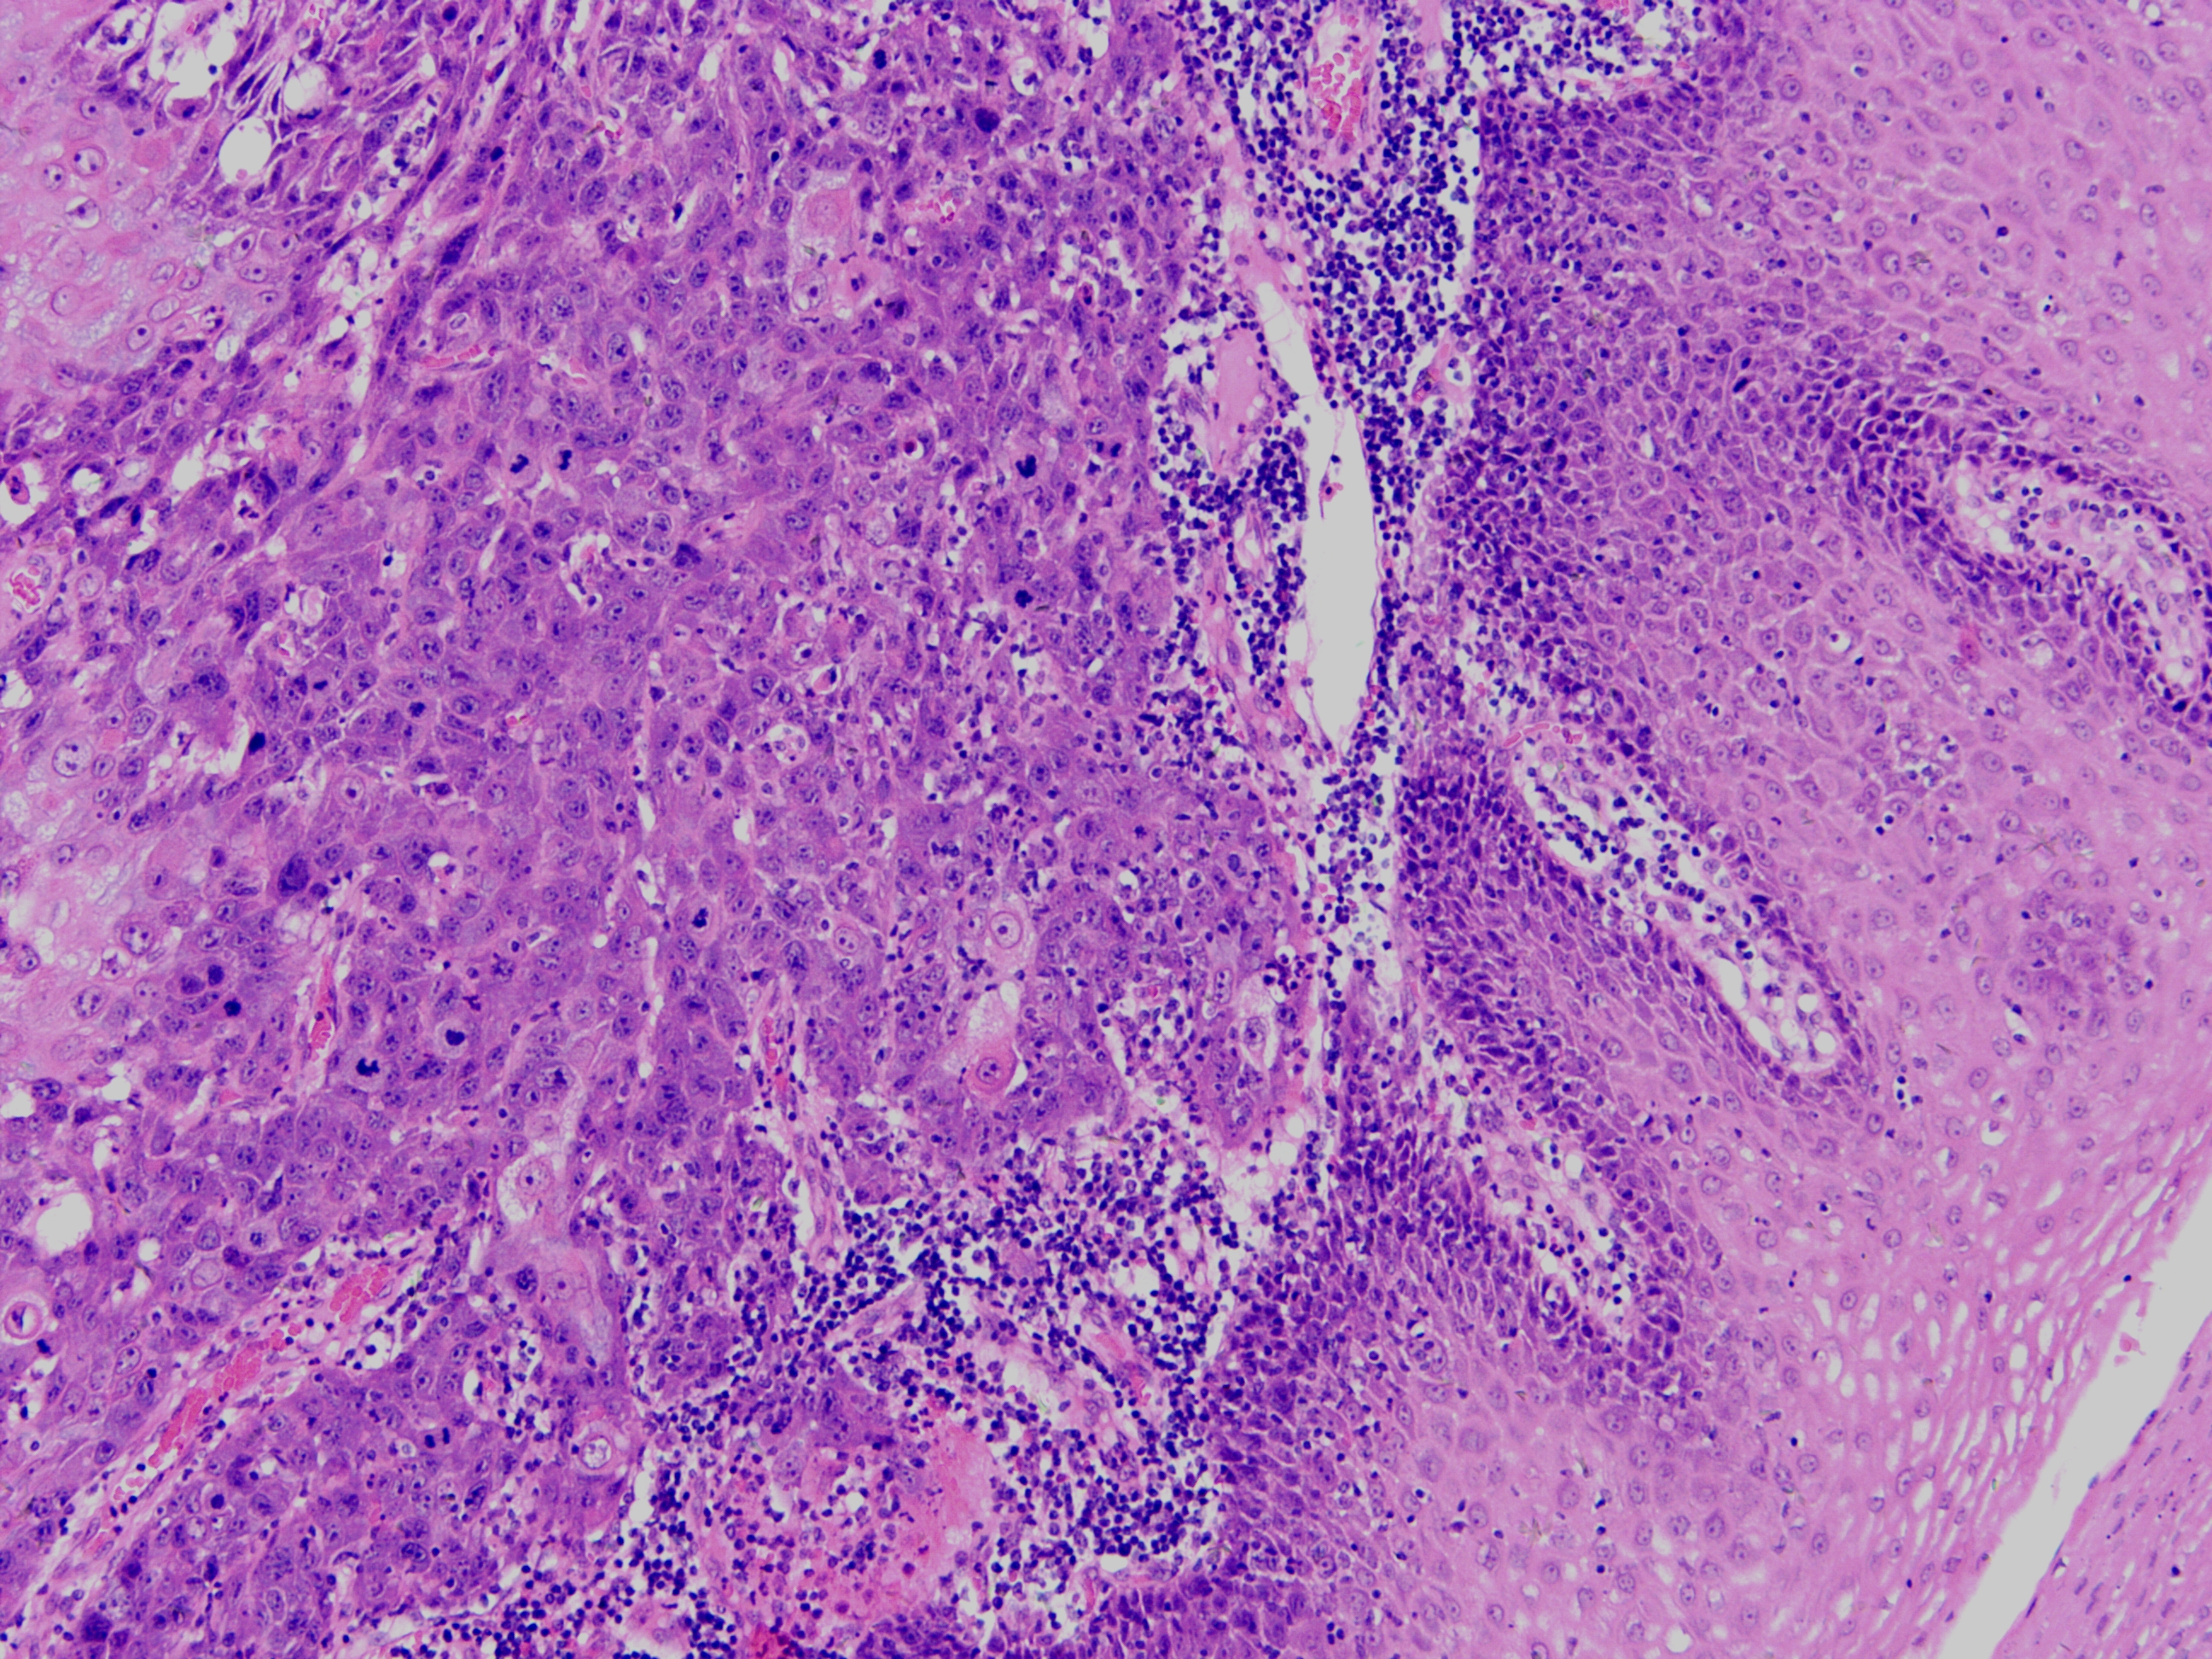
(H&E, 10× objective)
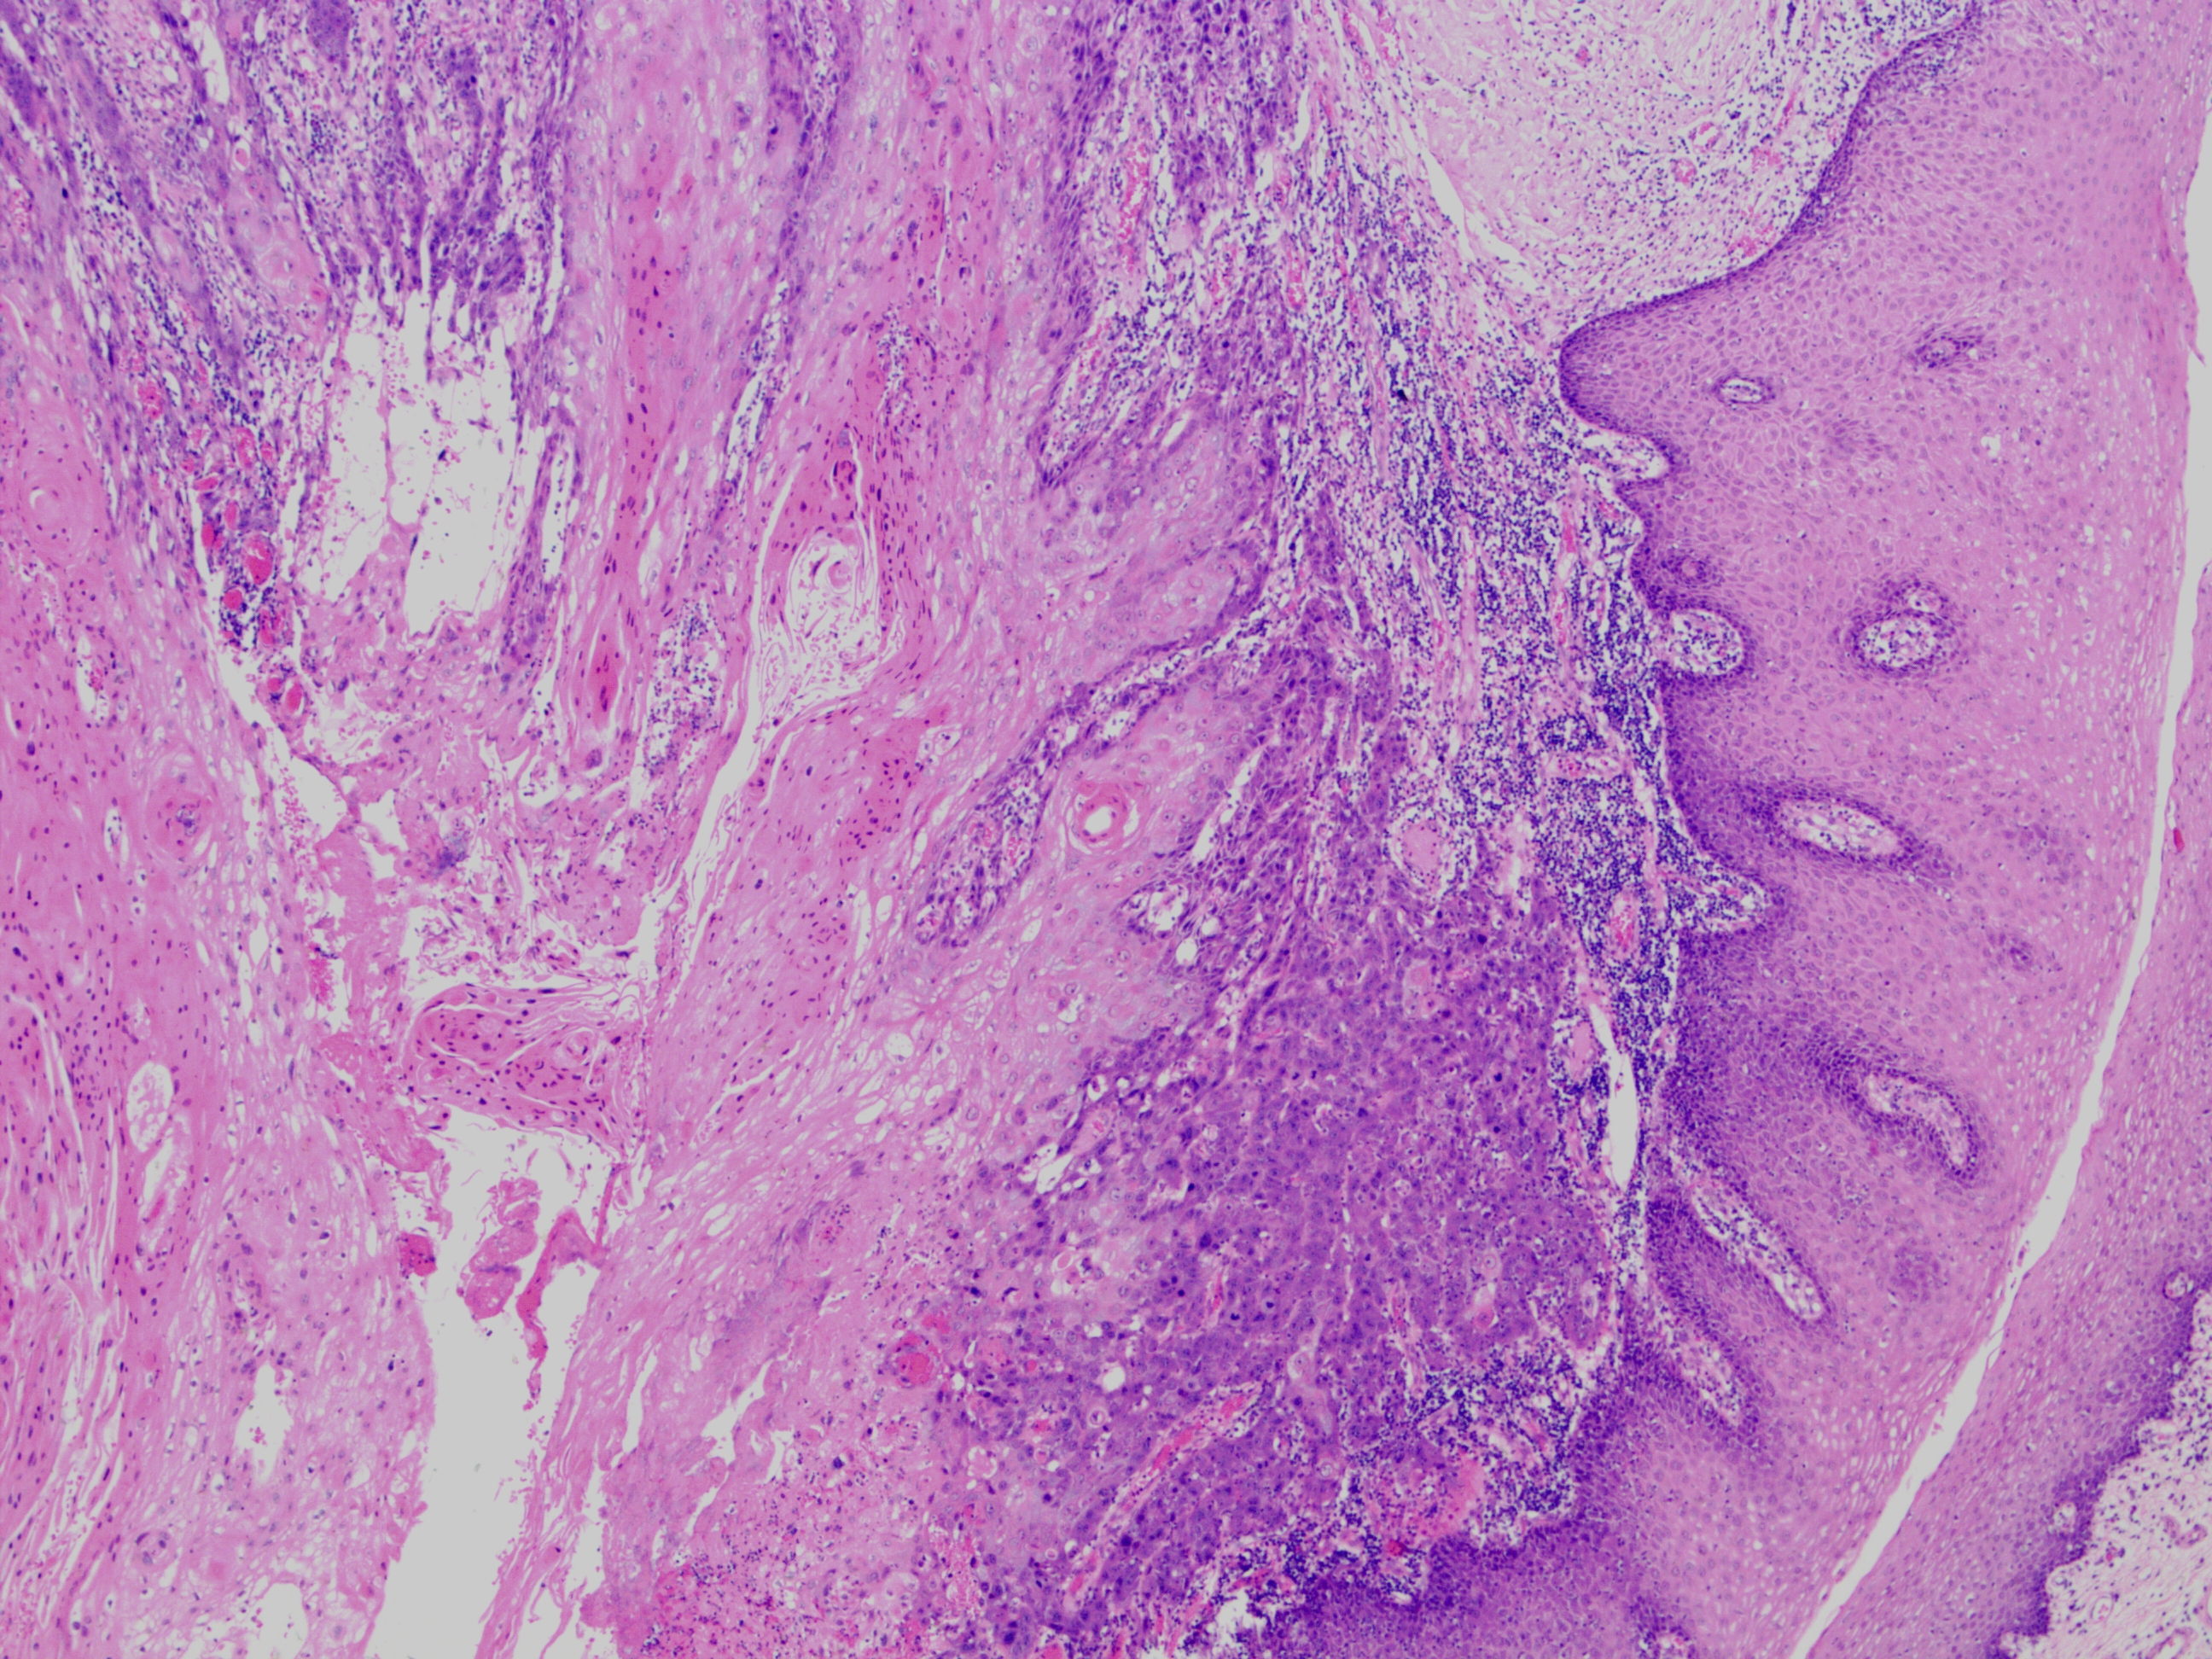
(H&E, 4× objective)
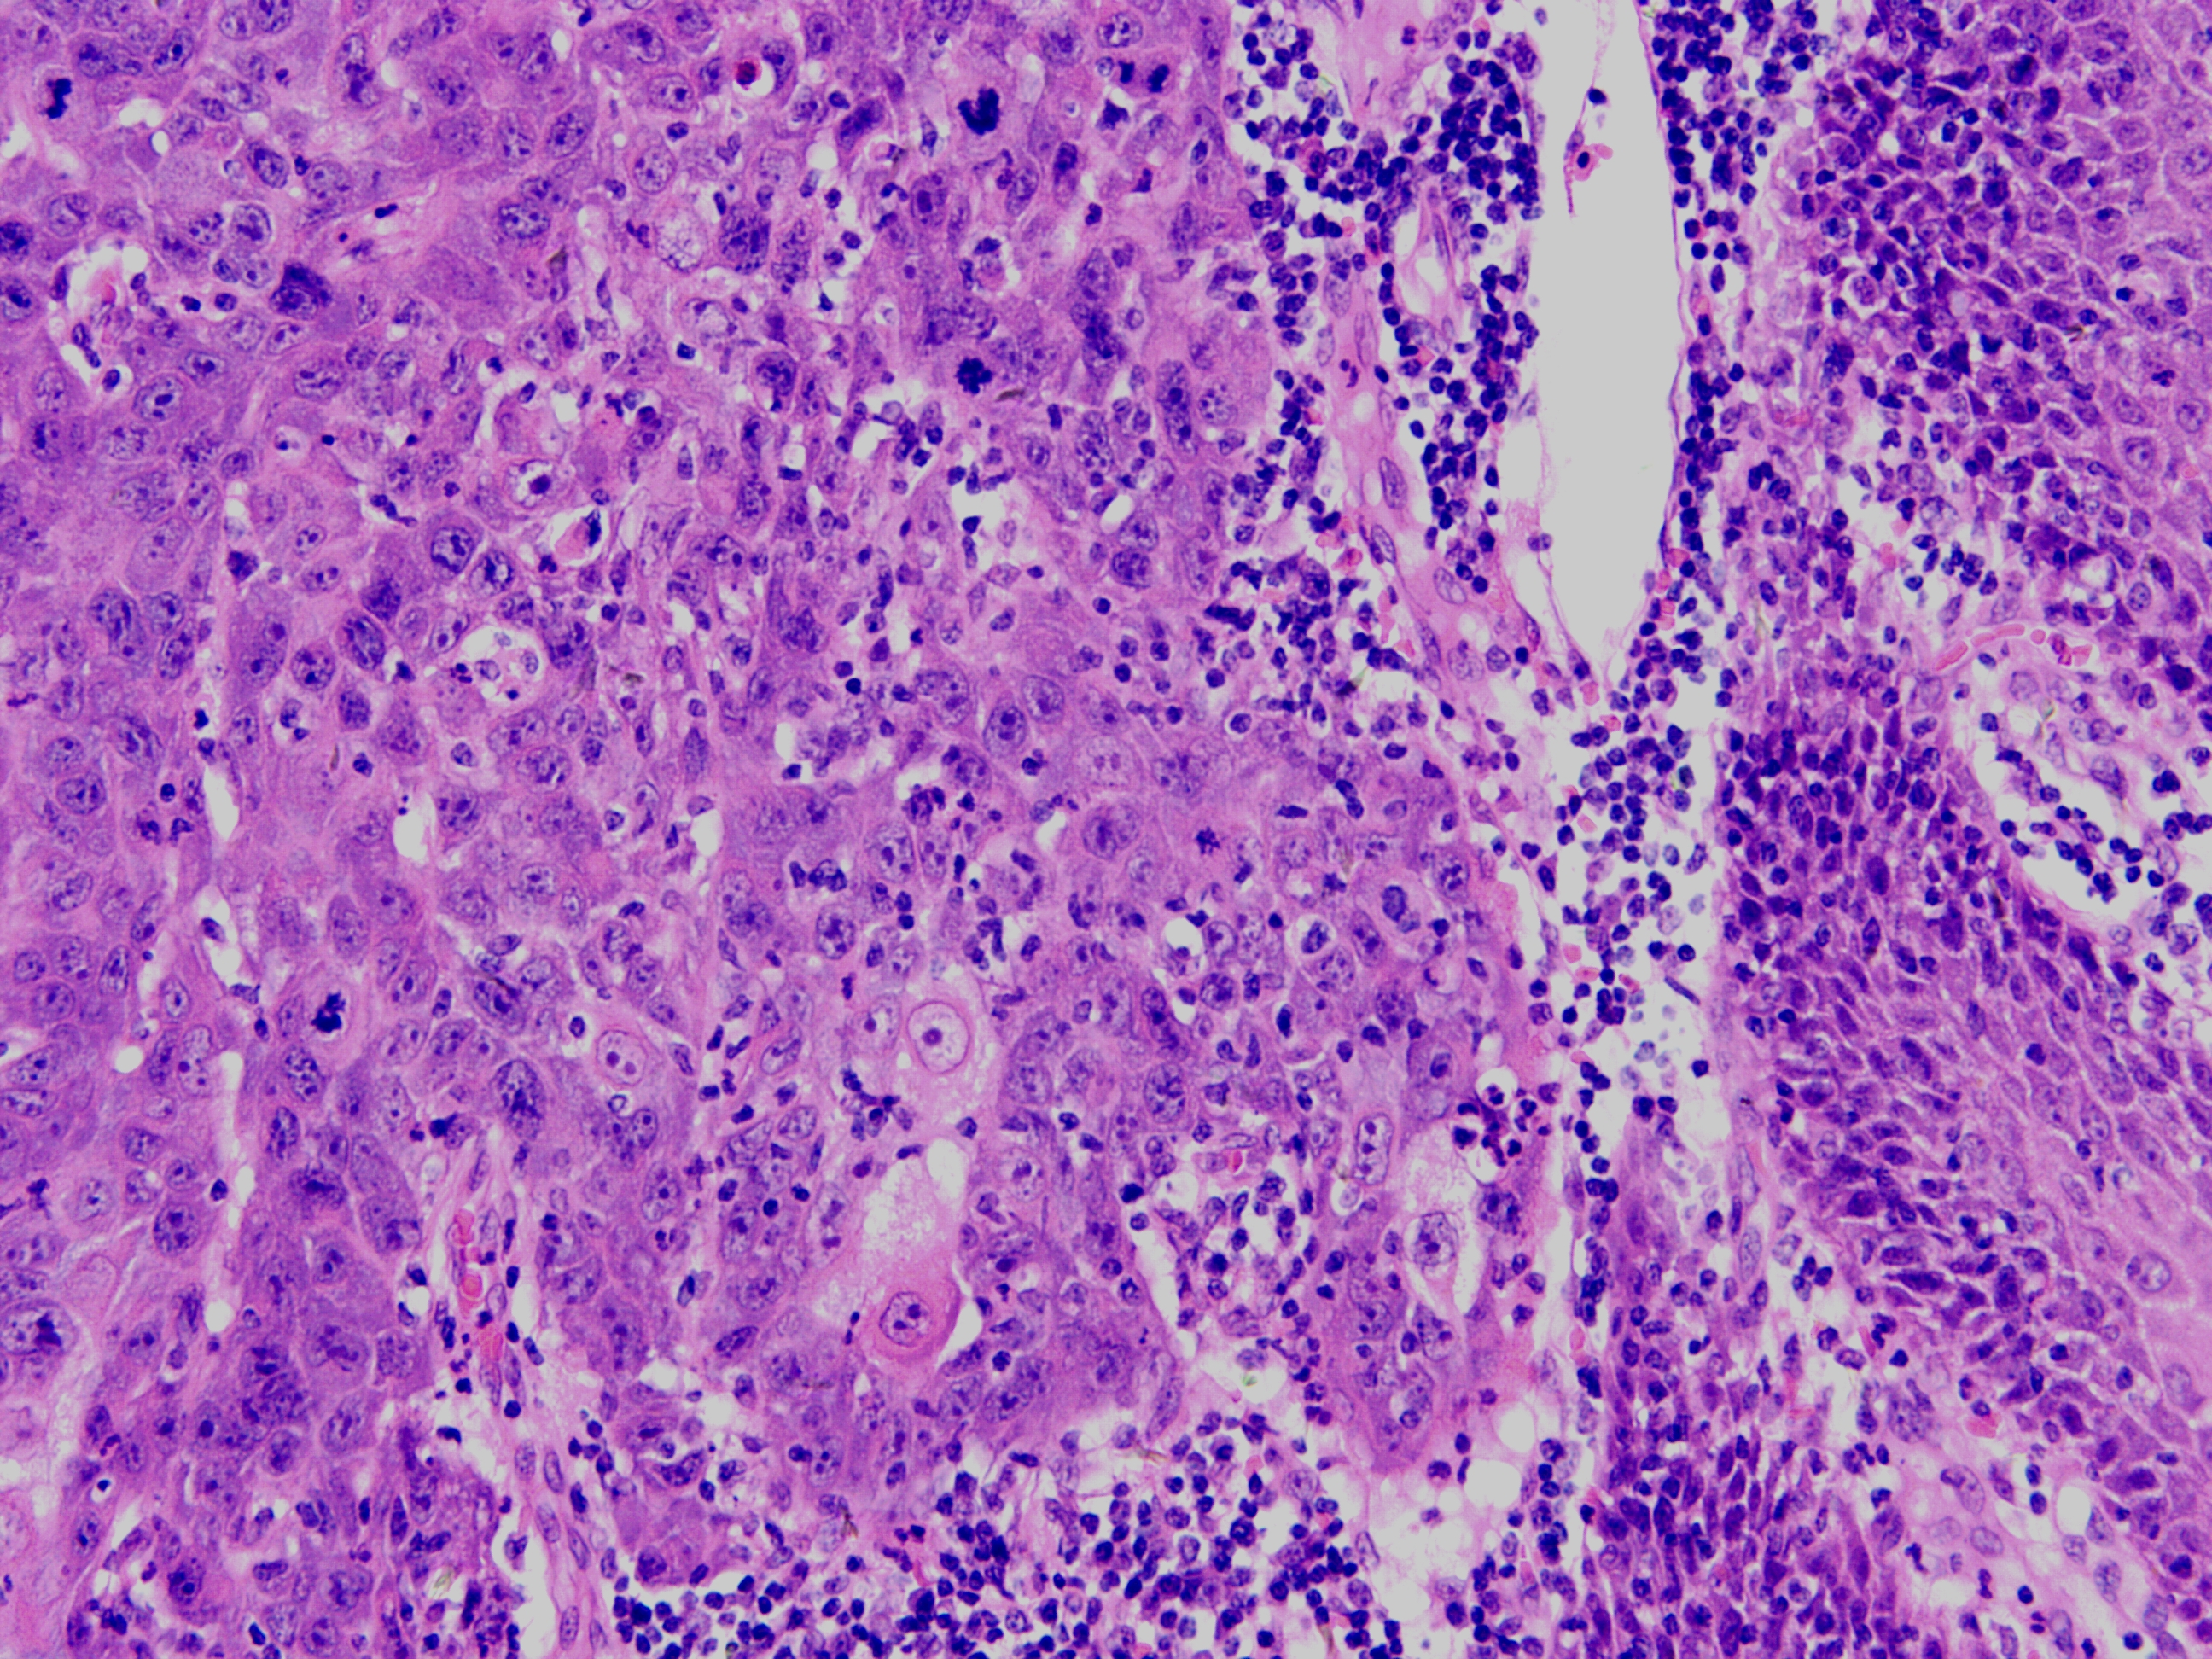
(H&E, 20× objective)
Hematoxylin and eosin section from the gingiva or jaw, with the tumor photographed through the microscope.
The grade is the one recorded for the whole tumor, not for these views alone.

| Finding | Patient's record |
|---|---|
| Diagnosis | oral squamous cell carcinoma |
| Tumor differentiation | moderately differentiated |